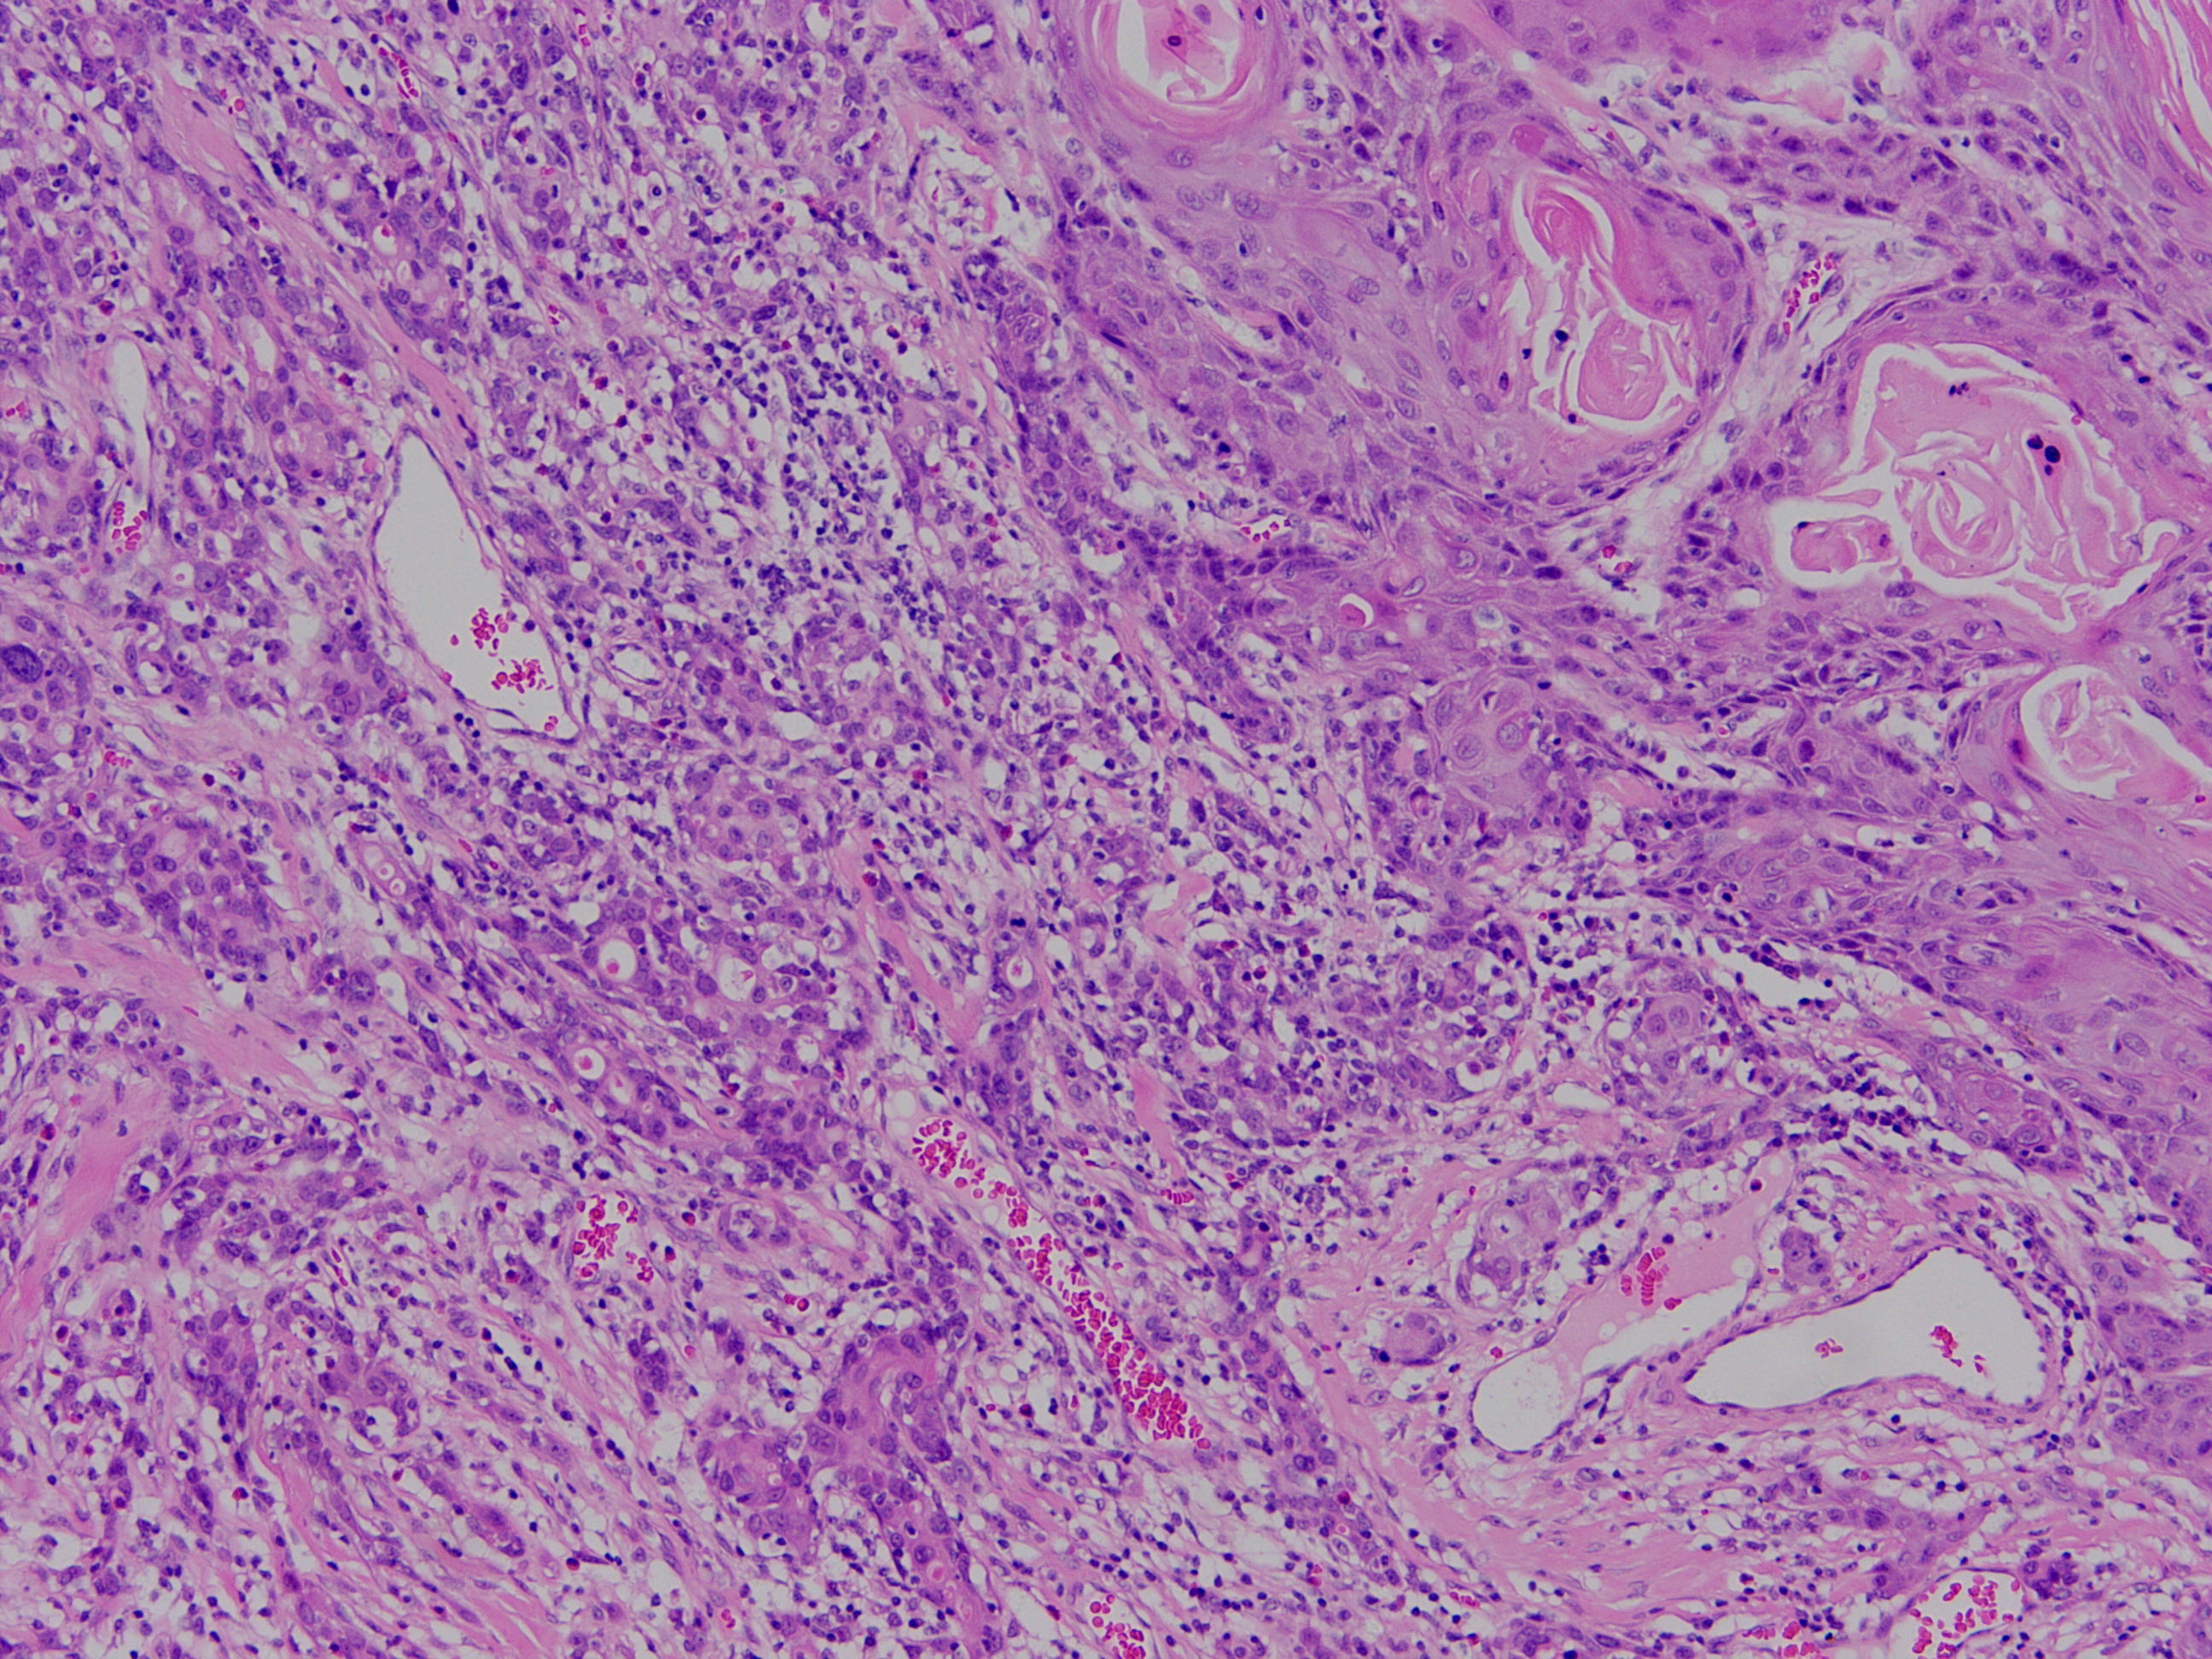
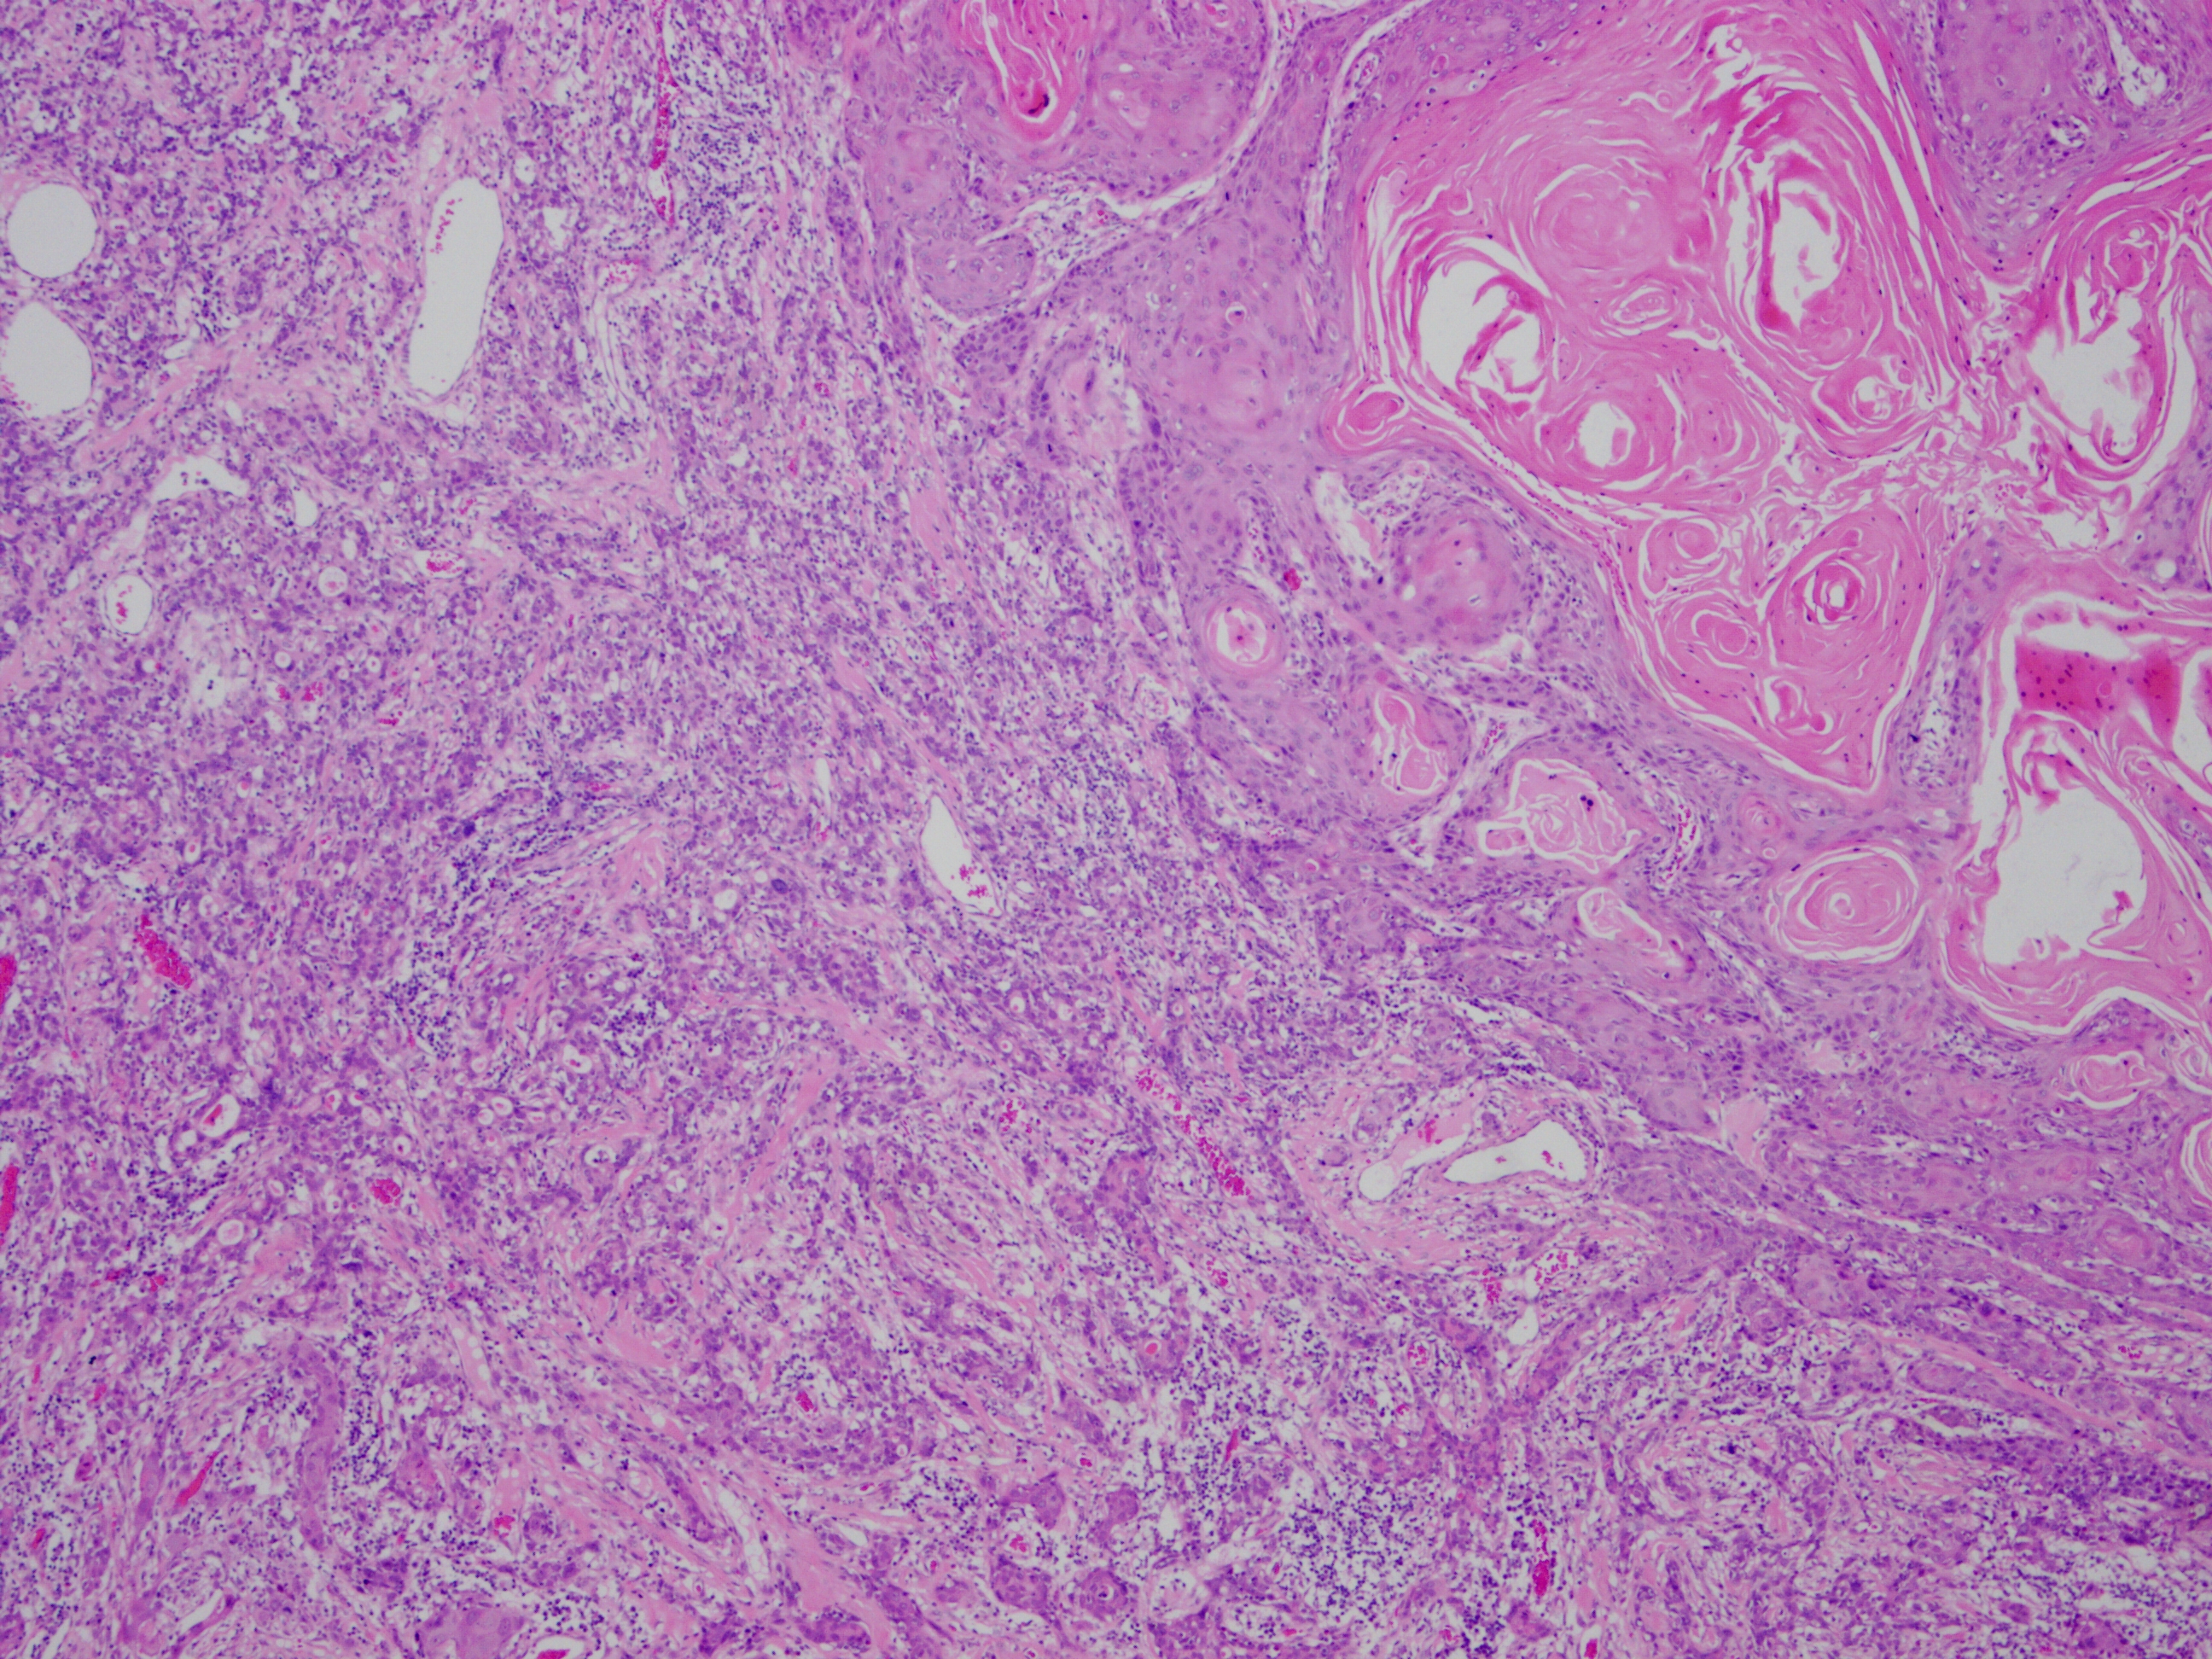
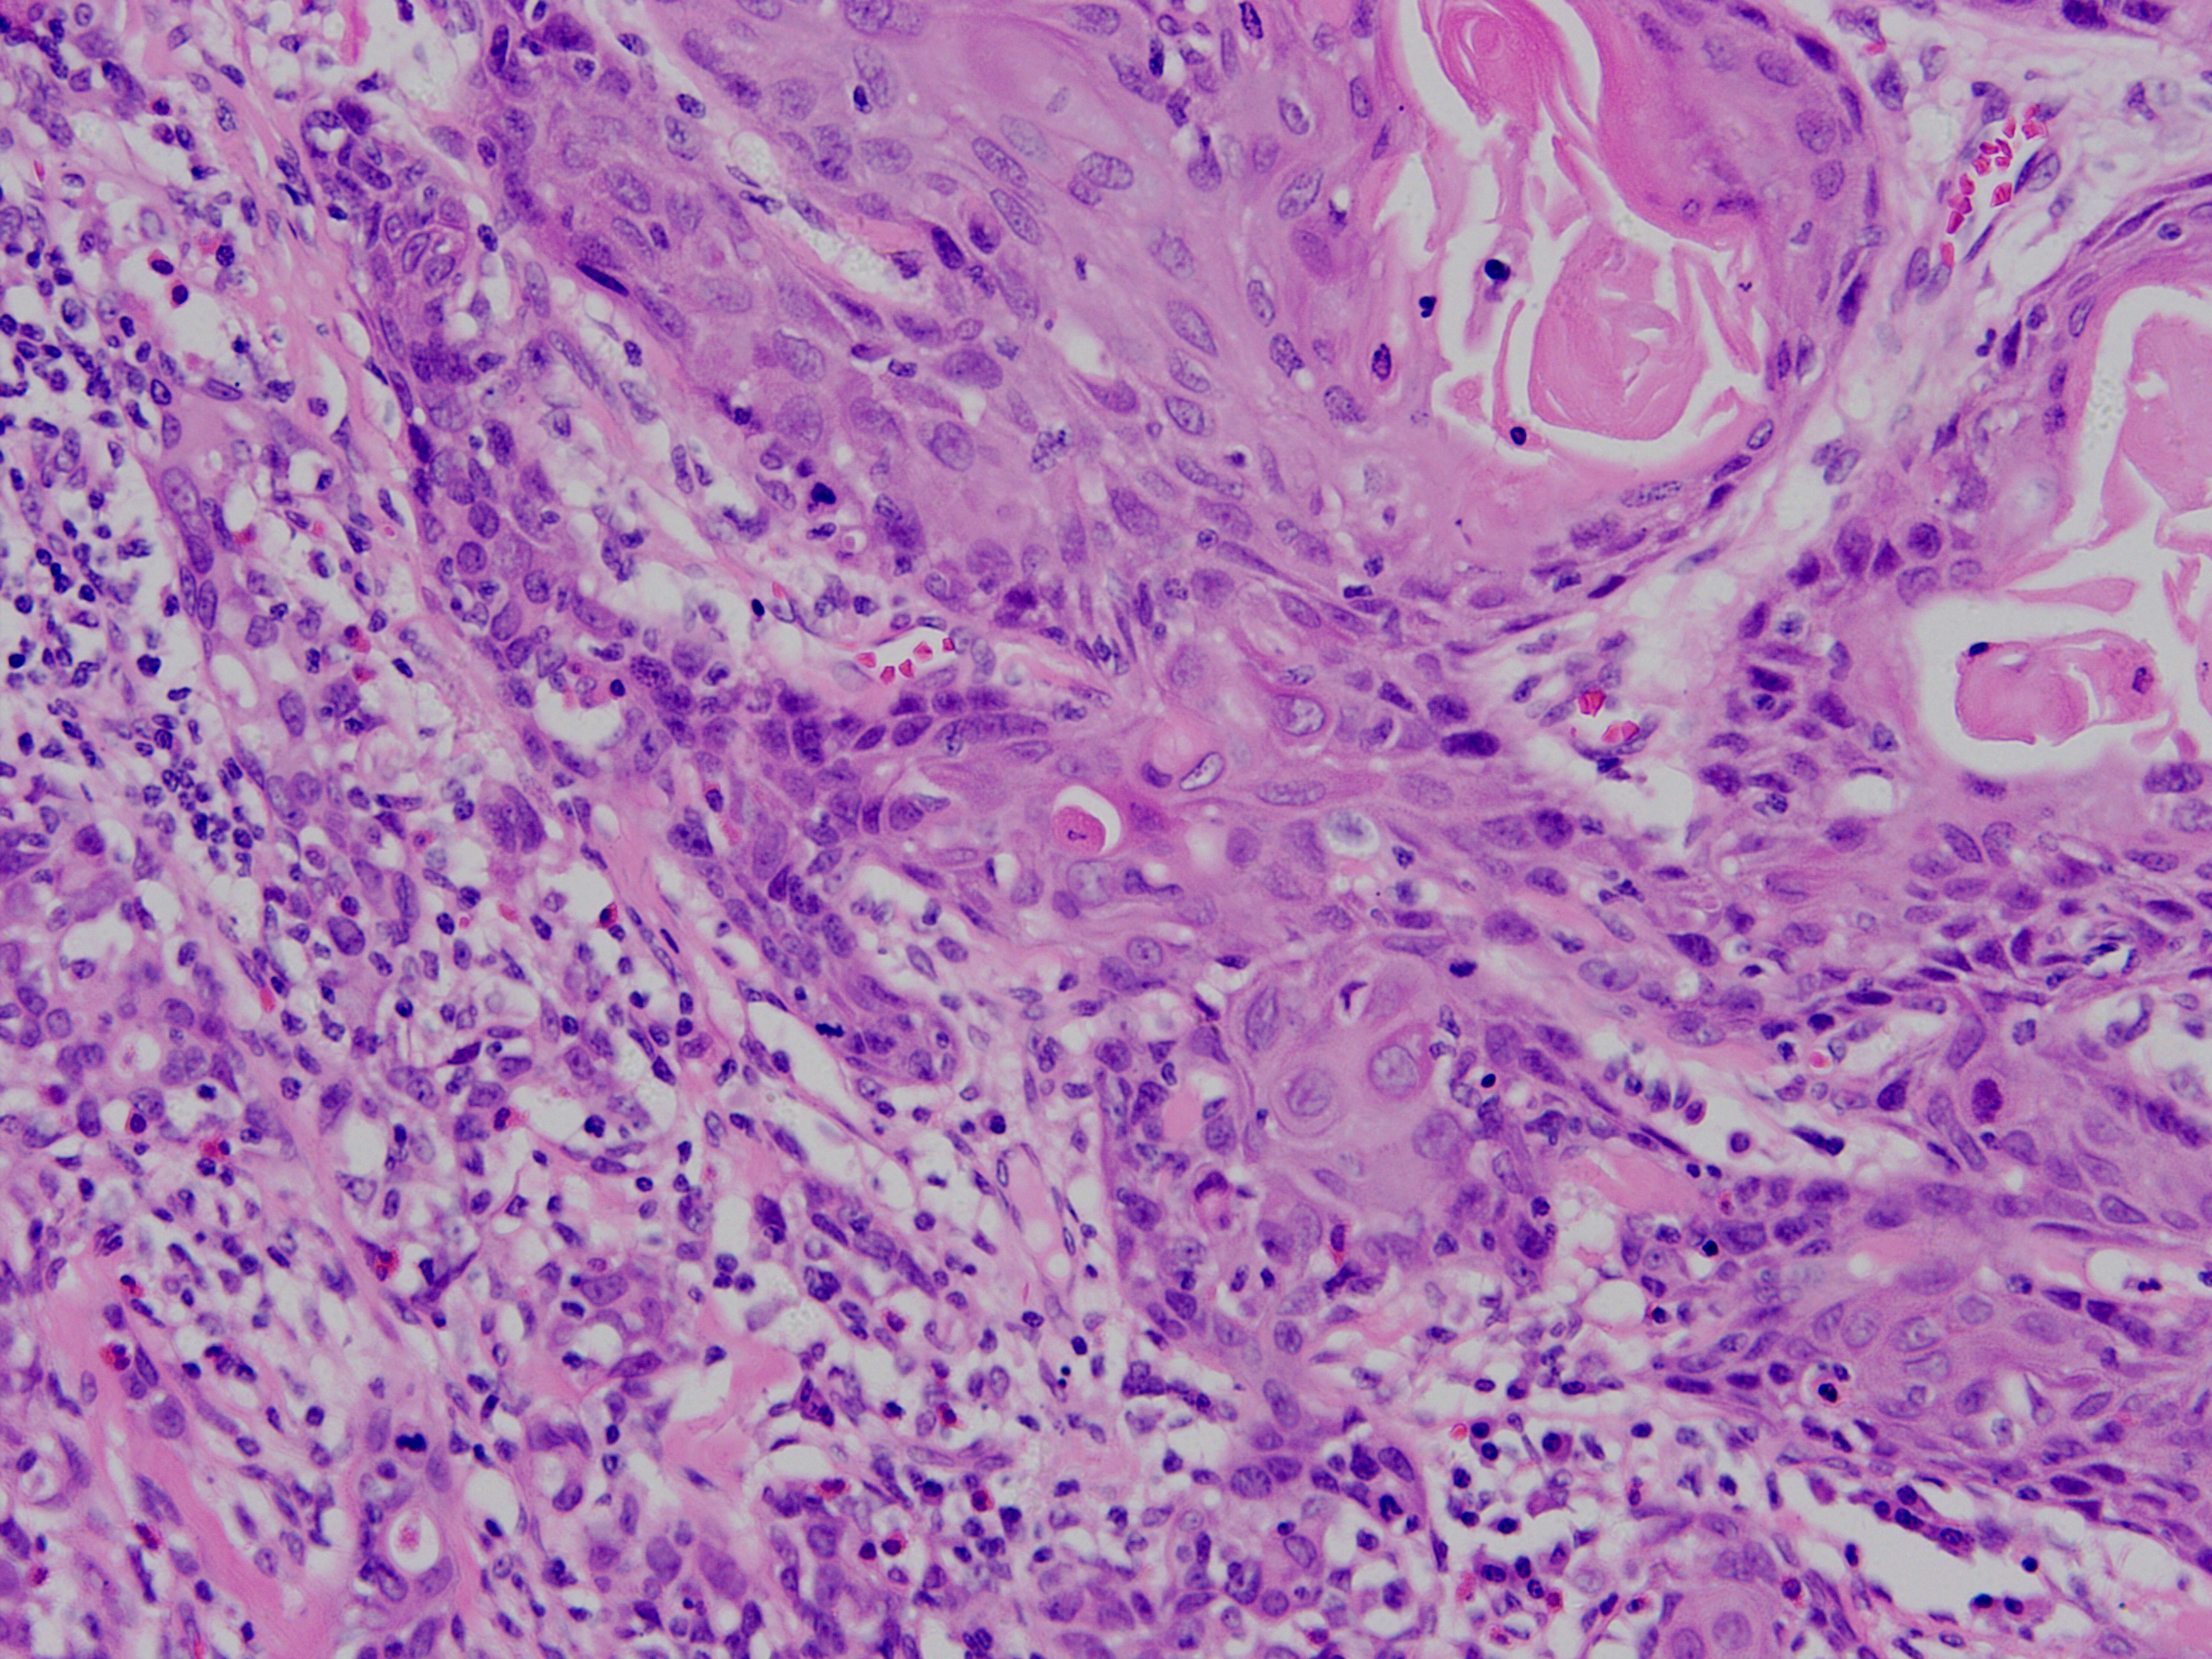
Histology of a lesion of the inner cheek (H&E). The pathologist photographed the central part of the tumor using 10x, 4x and 20x objectives, in that order.
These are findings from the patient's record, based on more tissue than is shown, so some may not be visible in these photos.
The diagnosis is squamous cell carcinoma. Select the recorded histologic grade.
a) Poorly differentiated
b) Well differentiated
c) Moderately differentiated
Answer: c) Moderately differentiated.
The record does not list vascular invasion, perineural invasion (PNI) or regional lymph node metastasis. The resection margin was recorded as negative.